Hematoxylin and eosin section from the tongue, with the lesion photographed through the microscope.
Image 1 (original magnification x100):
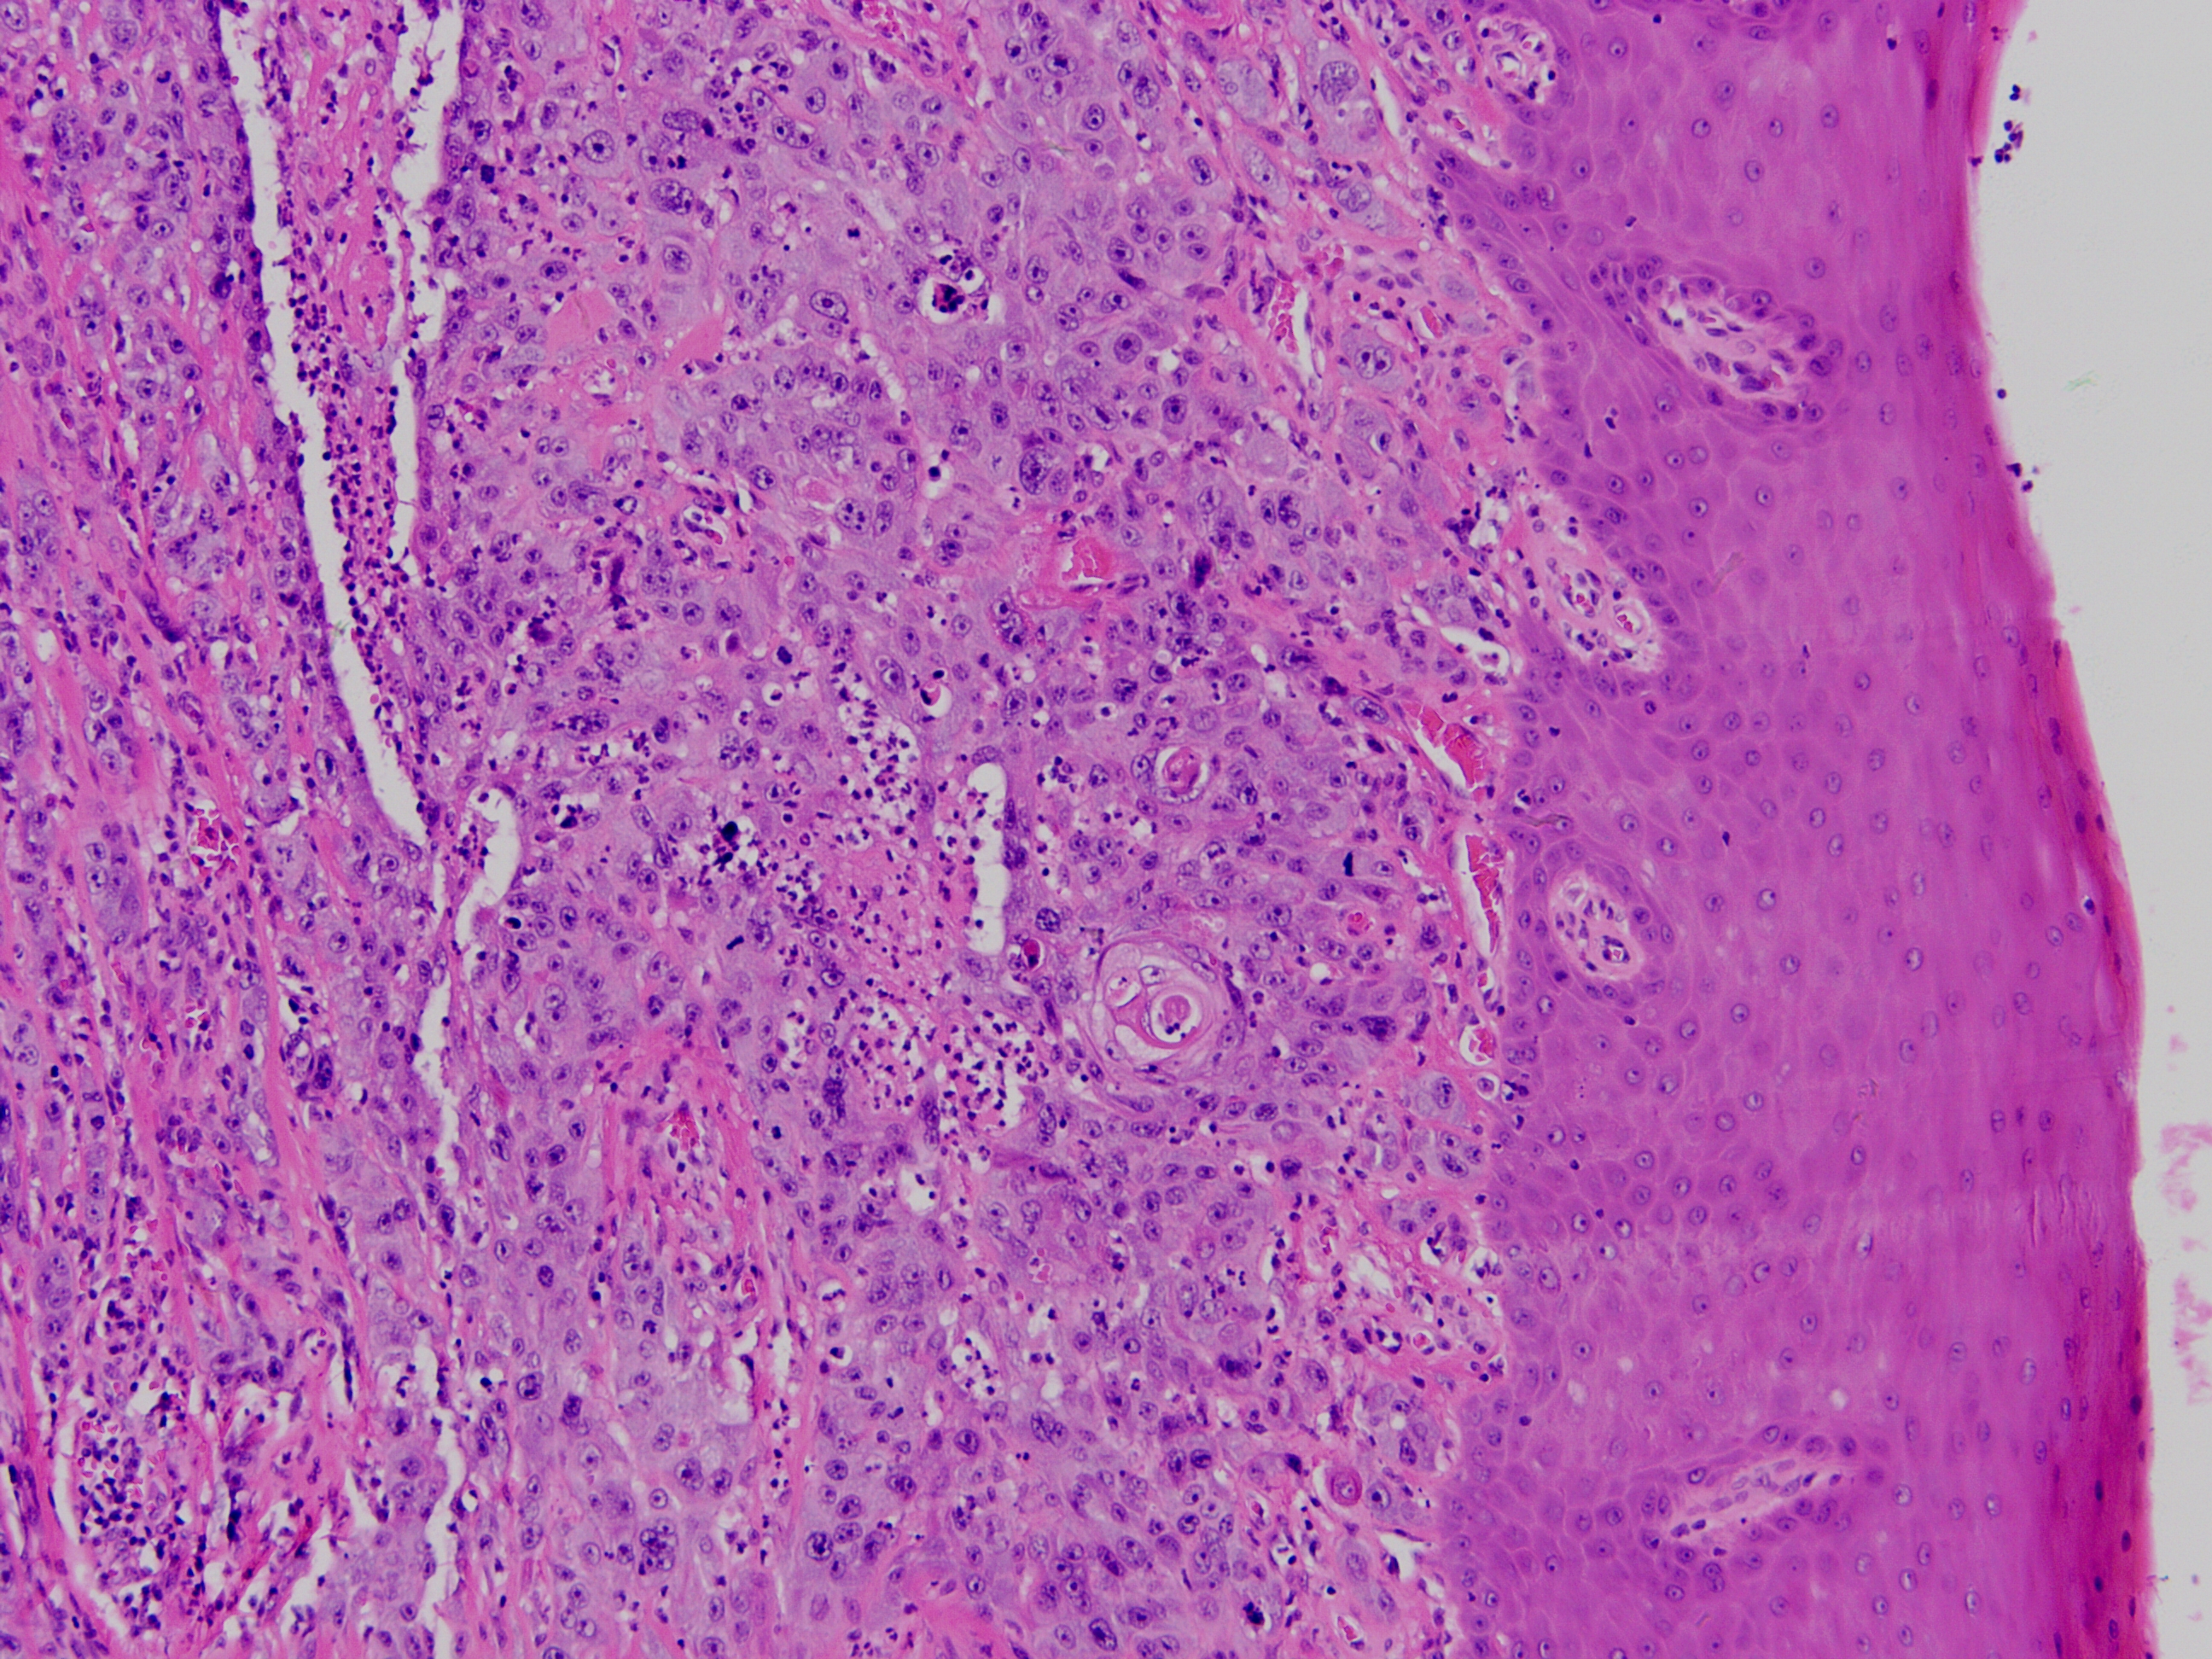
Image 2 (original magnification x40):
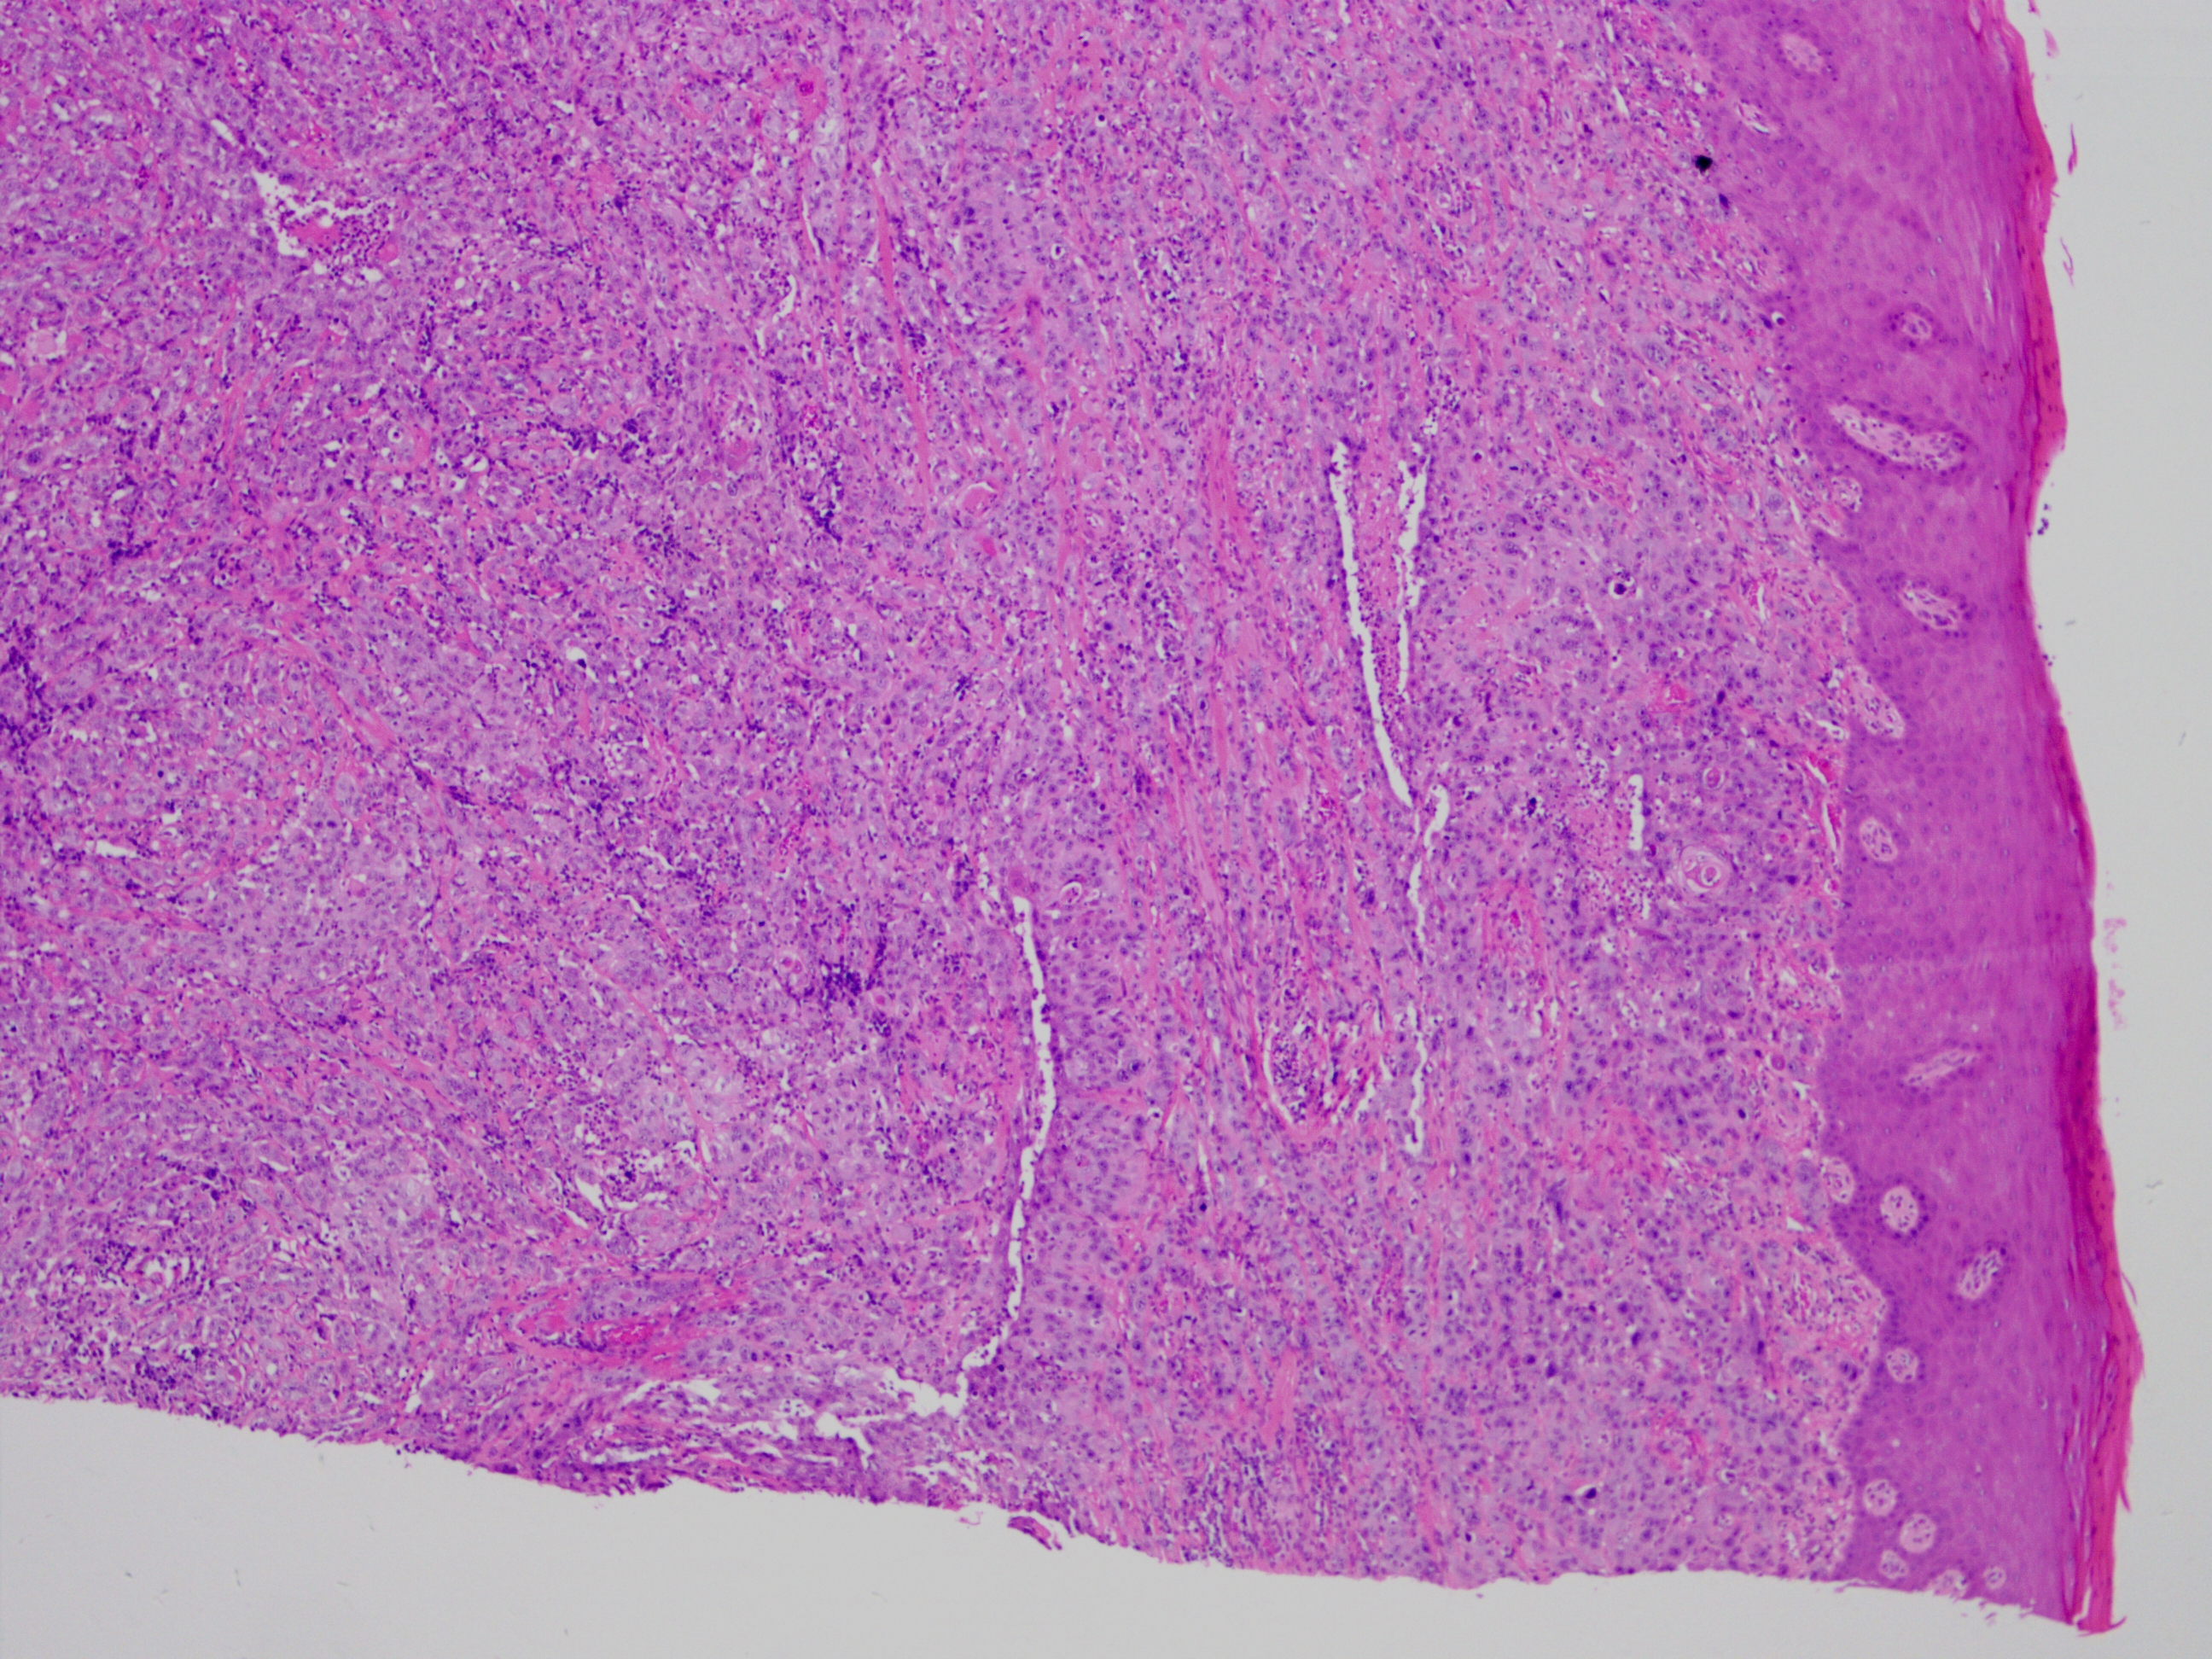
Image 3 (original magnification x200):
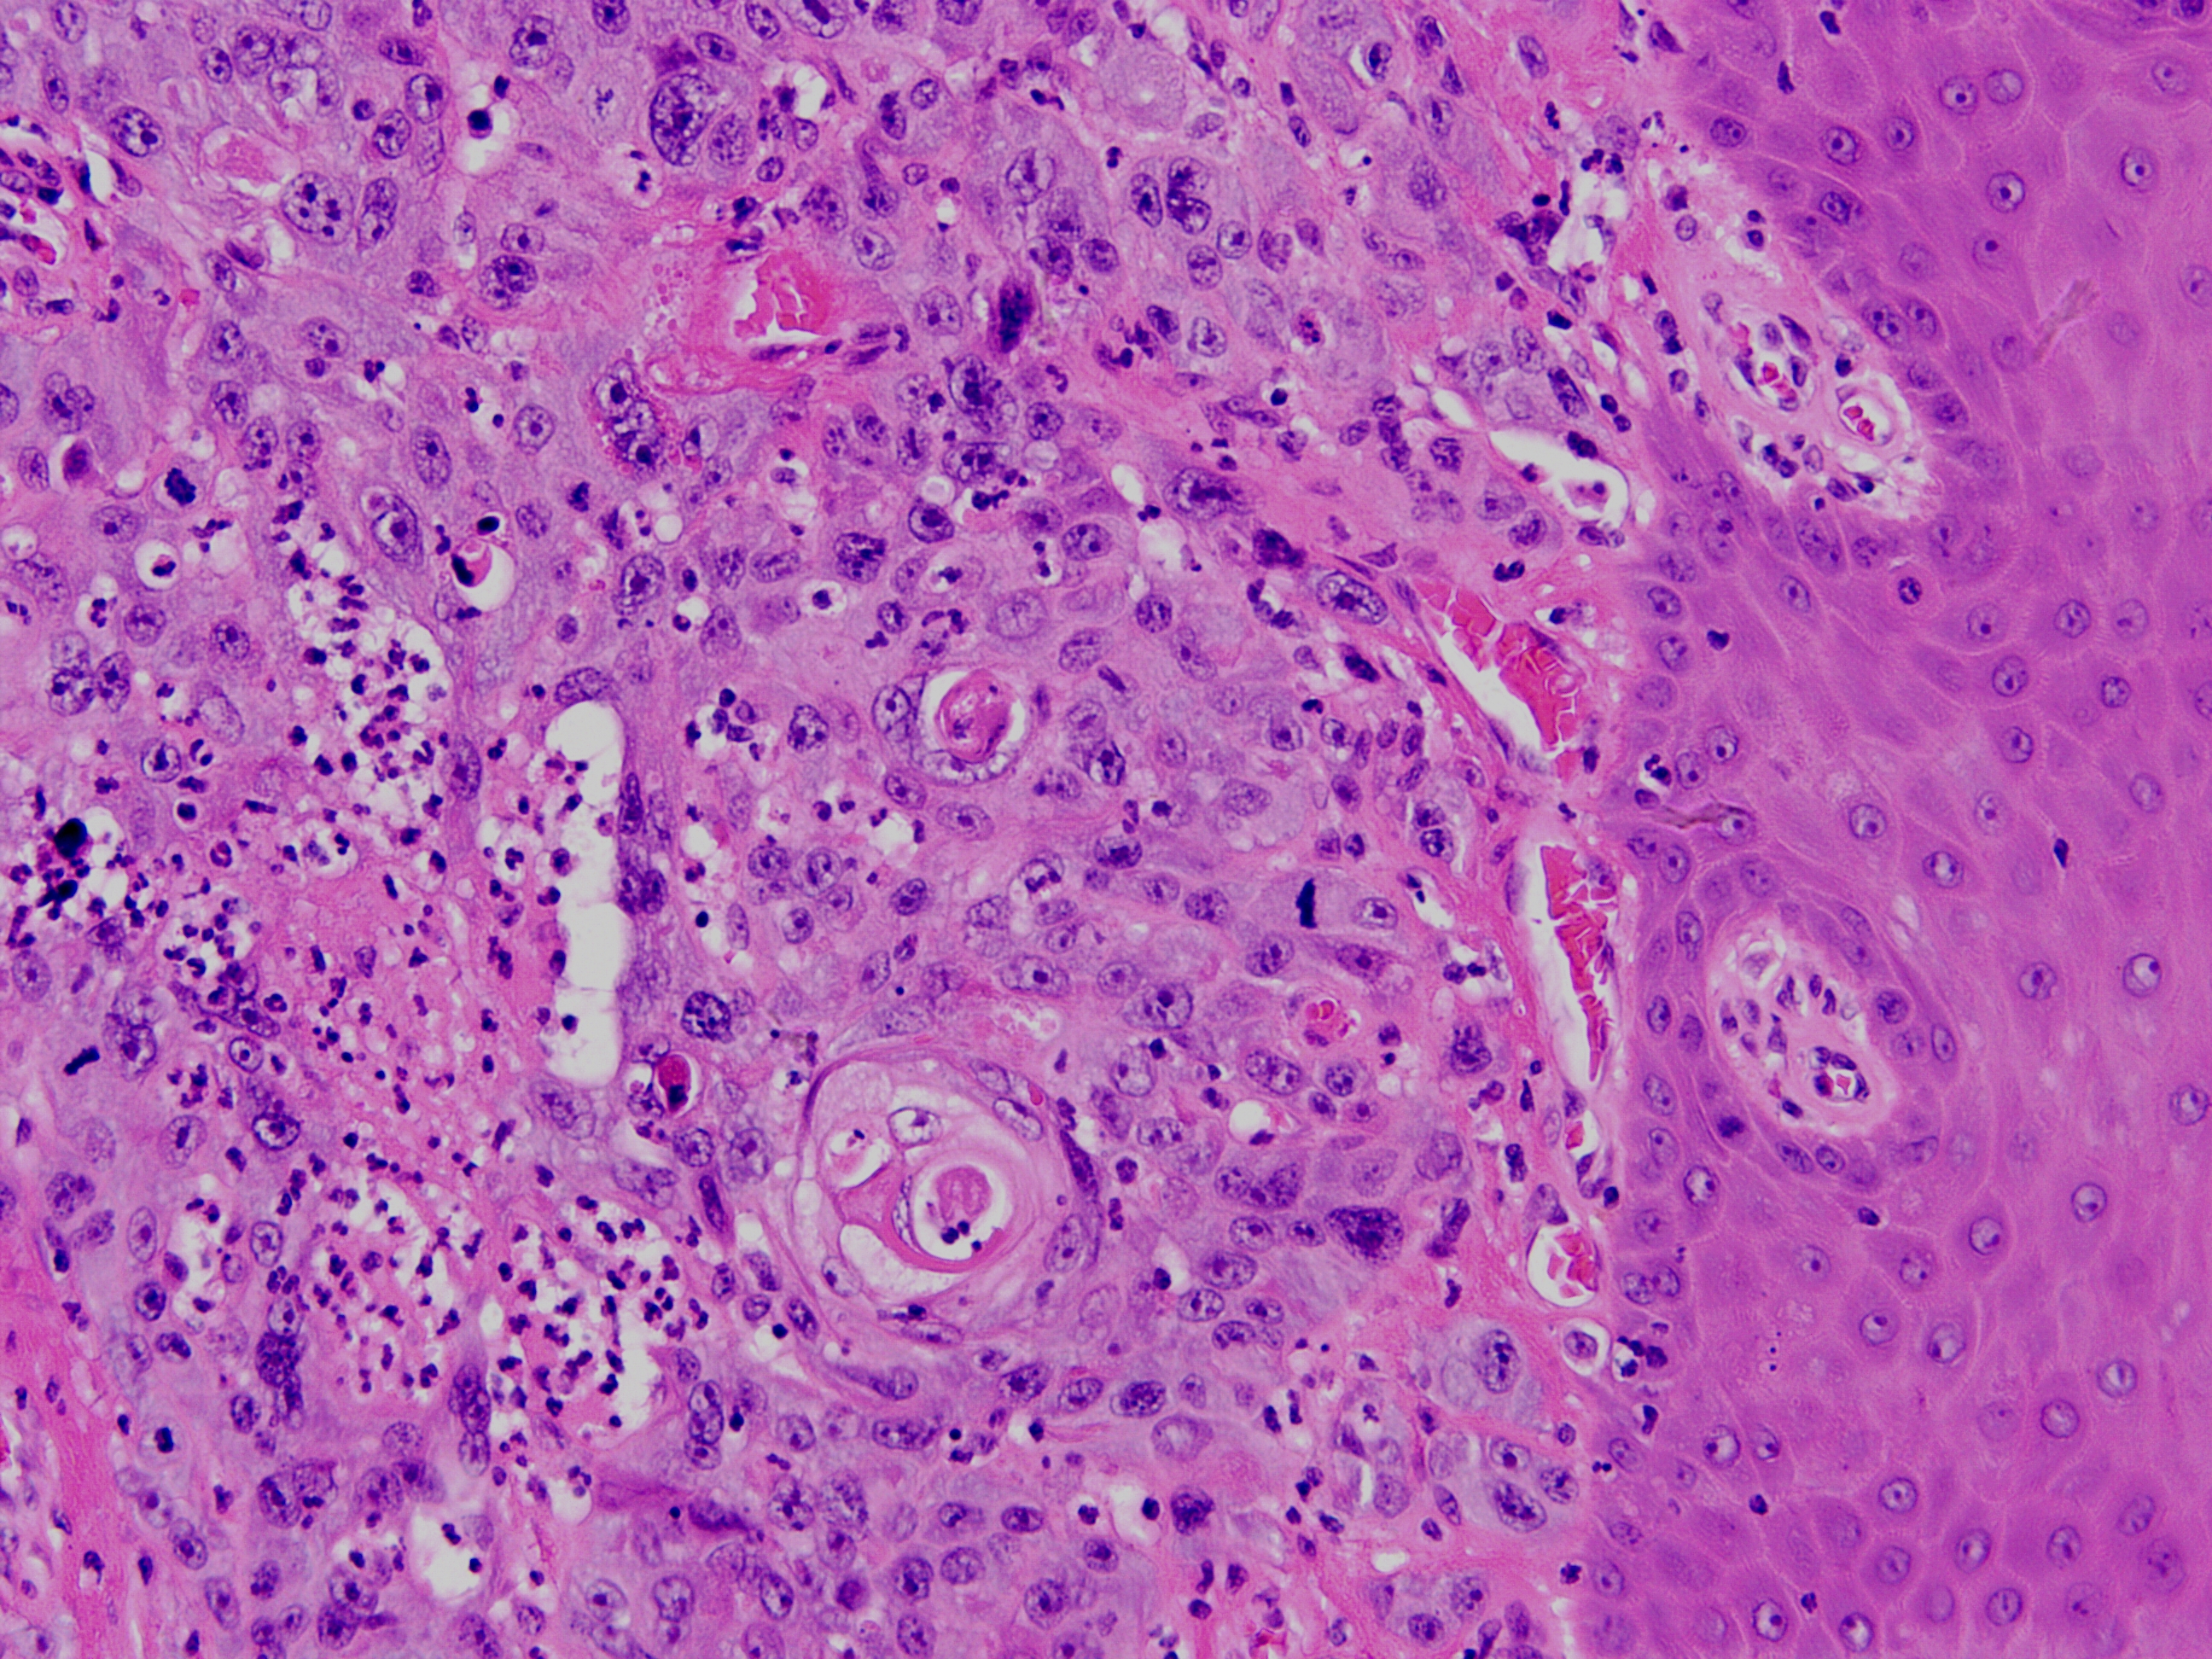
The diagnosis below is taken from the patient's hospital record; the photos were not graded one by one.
The recorded diagnosis is poorly differentiated squamous cell carcinoma (G3).